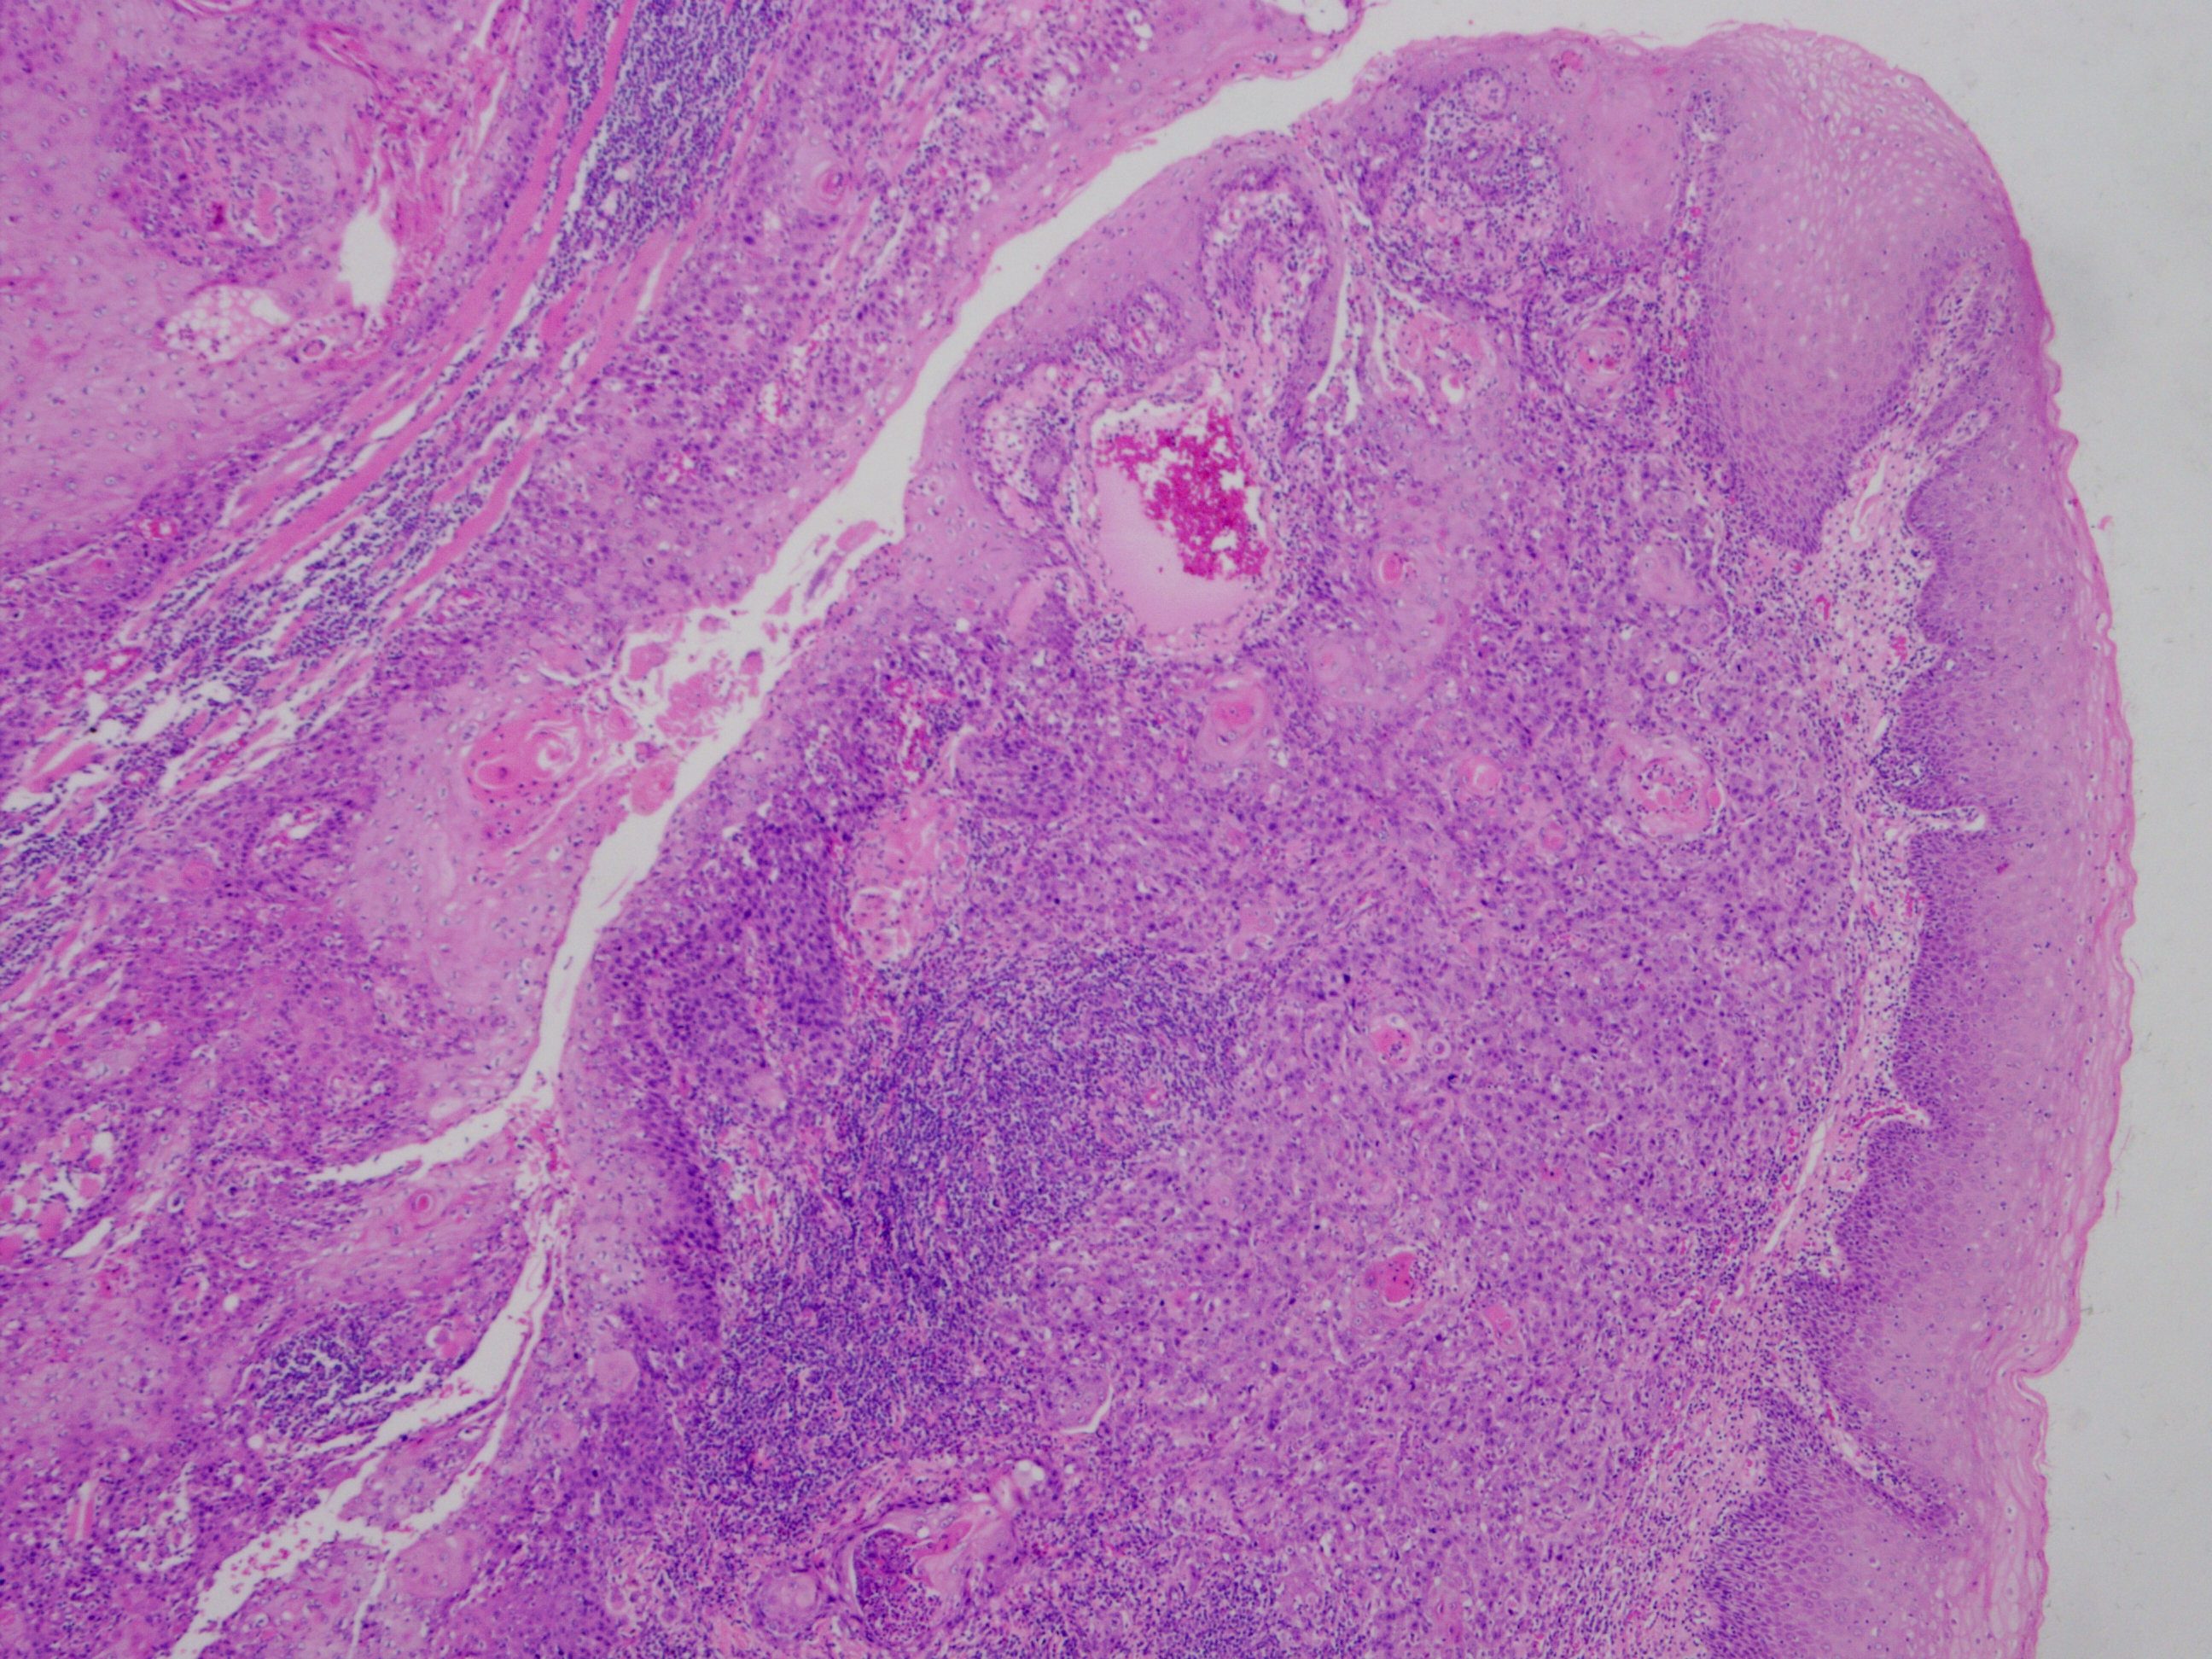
Figure 1. H&E, 4x objective.
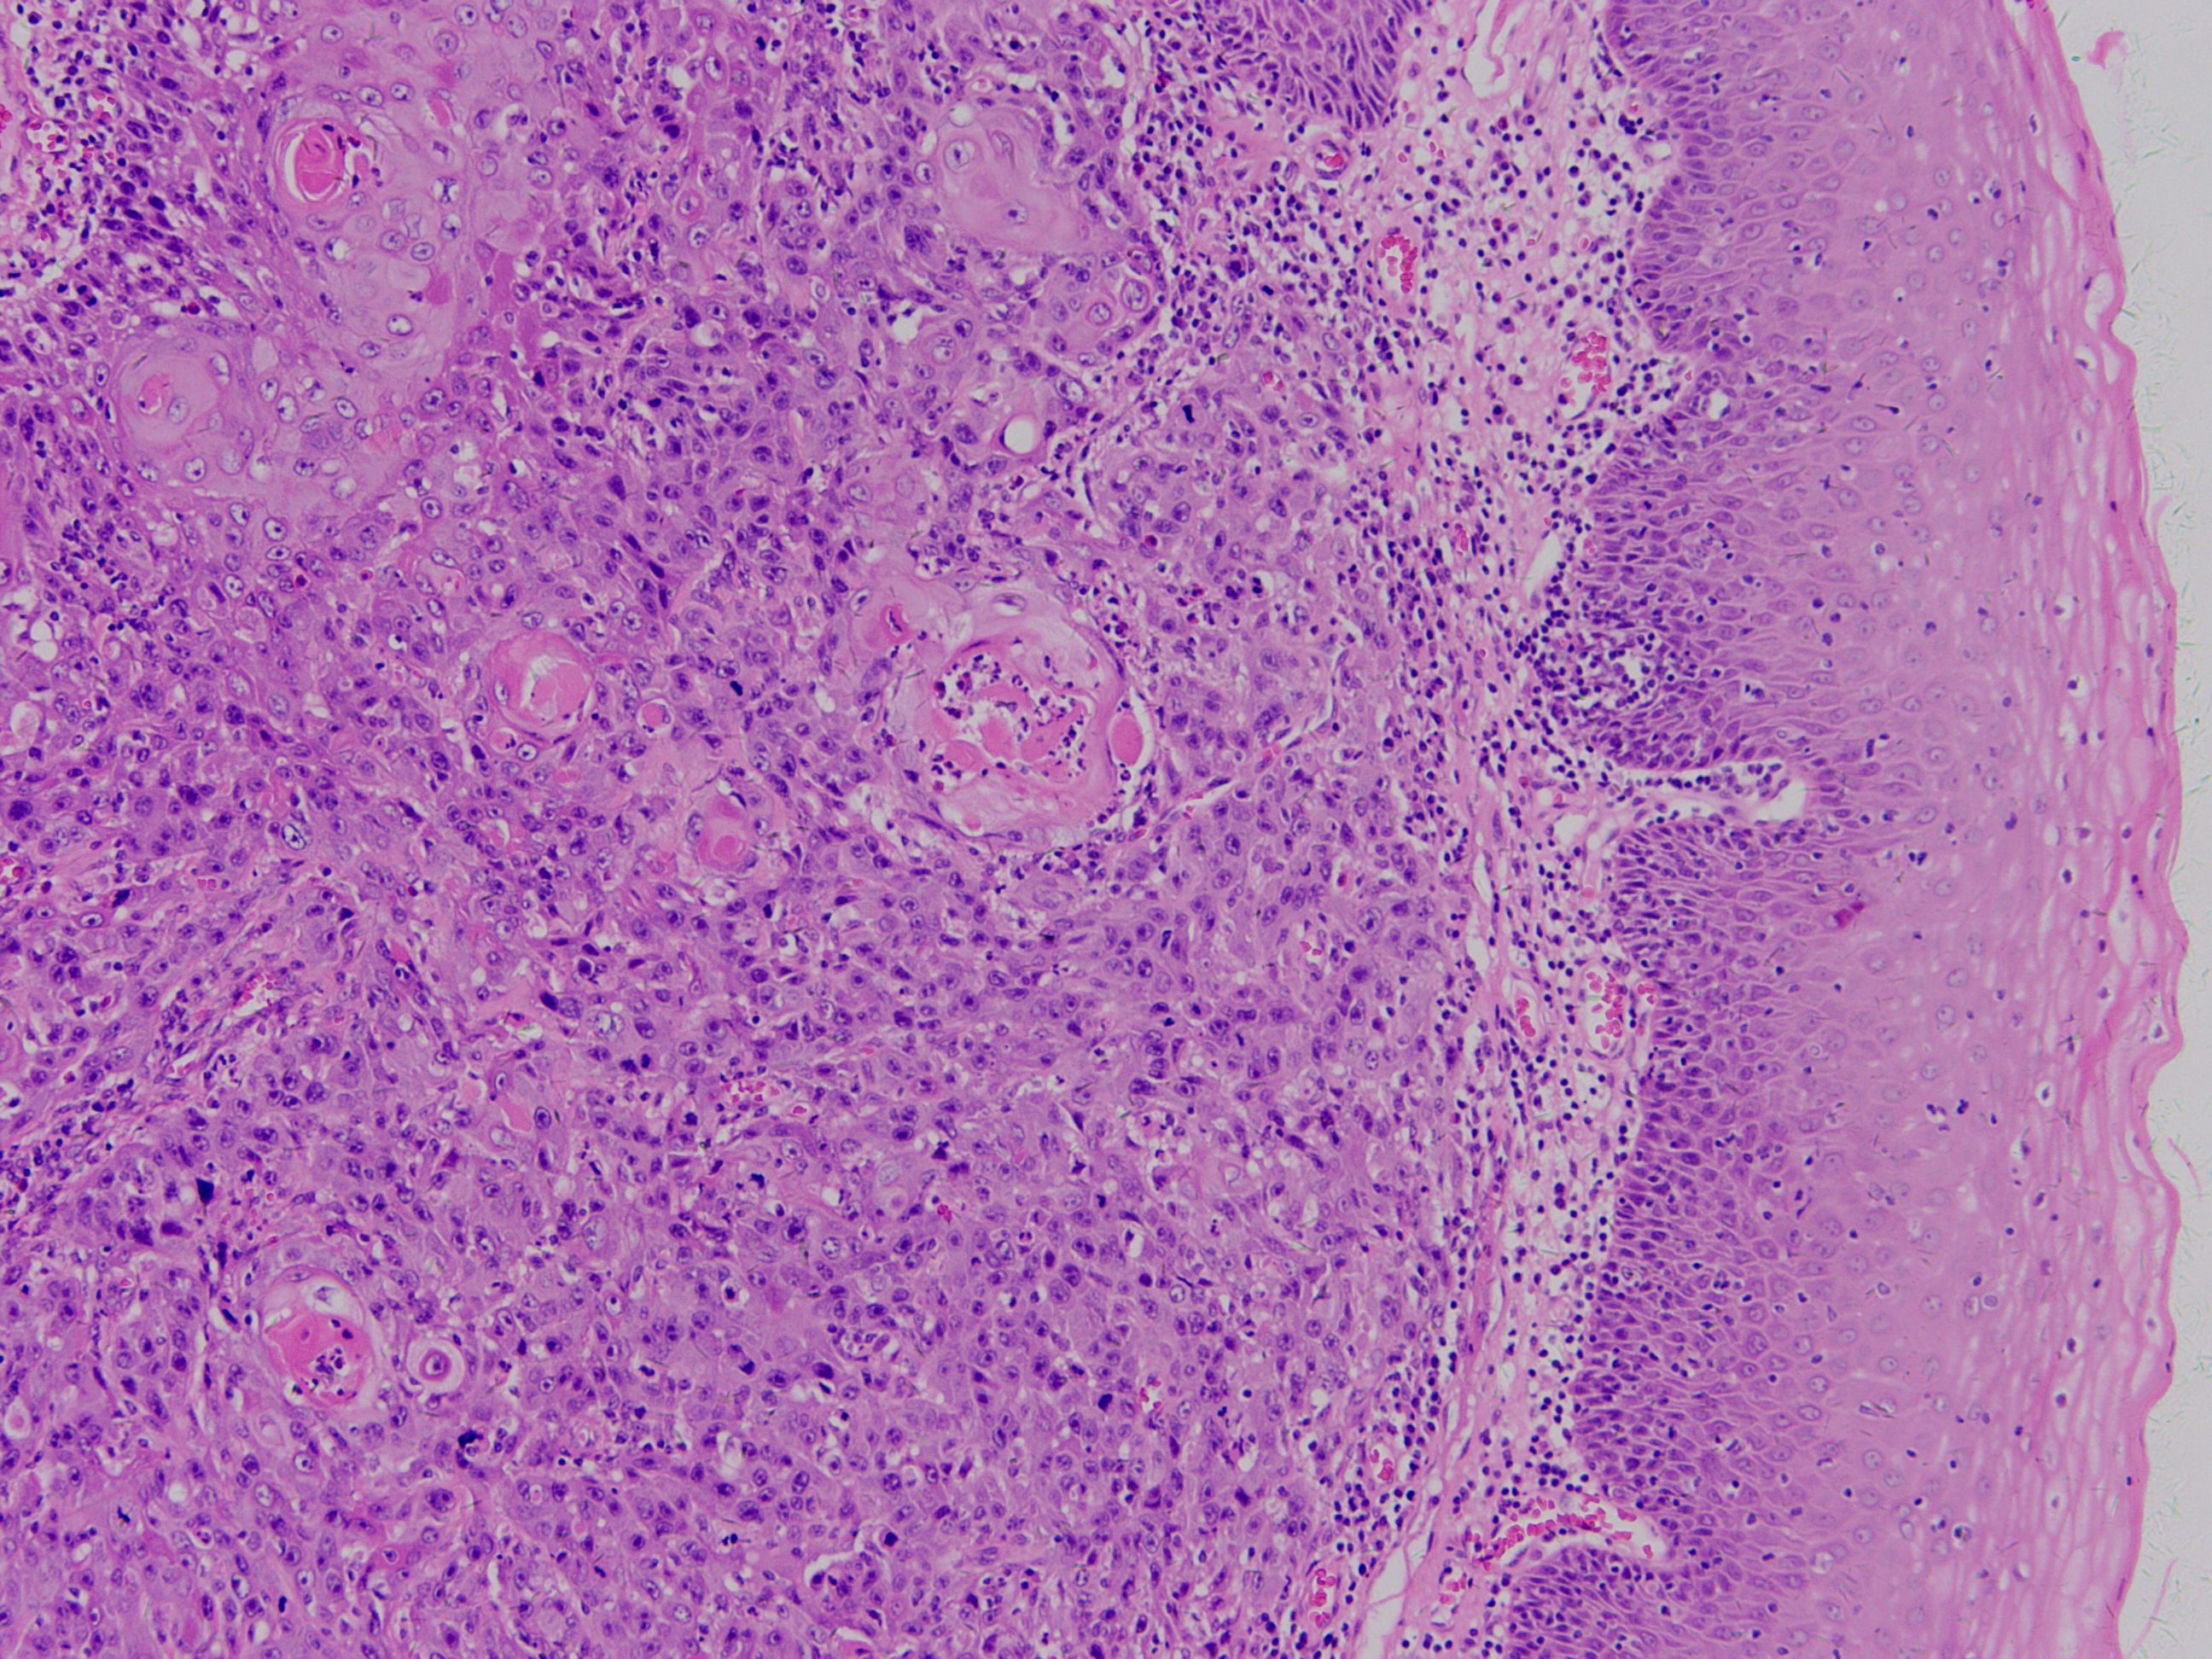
Figure 2. H&E, 10x objective.
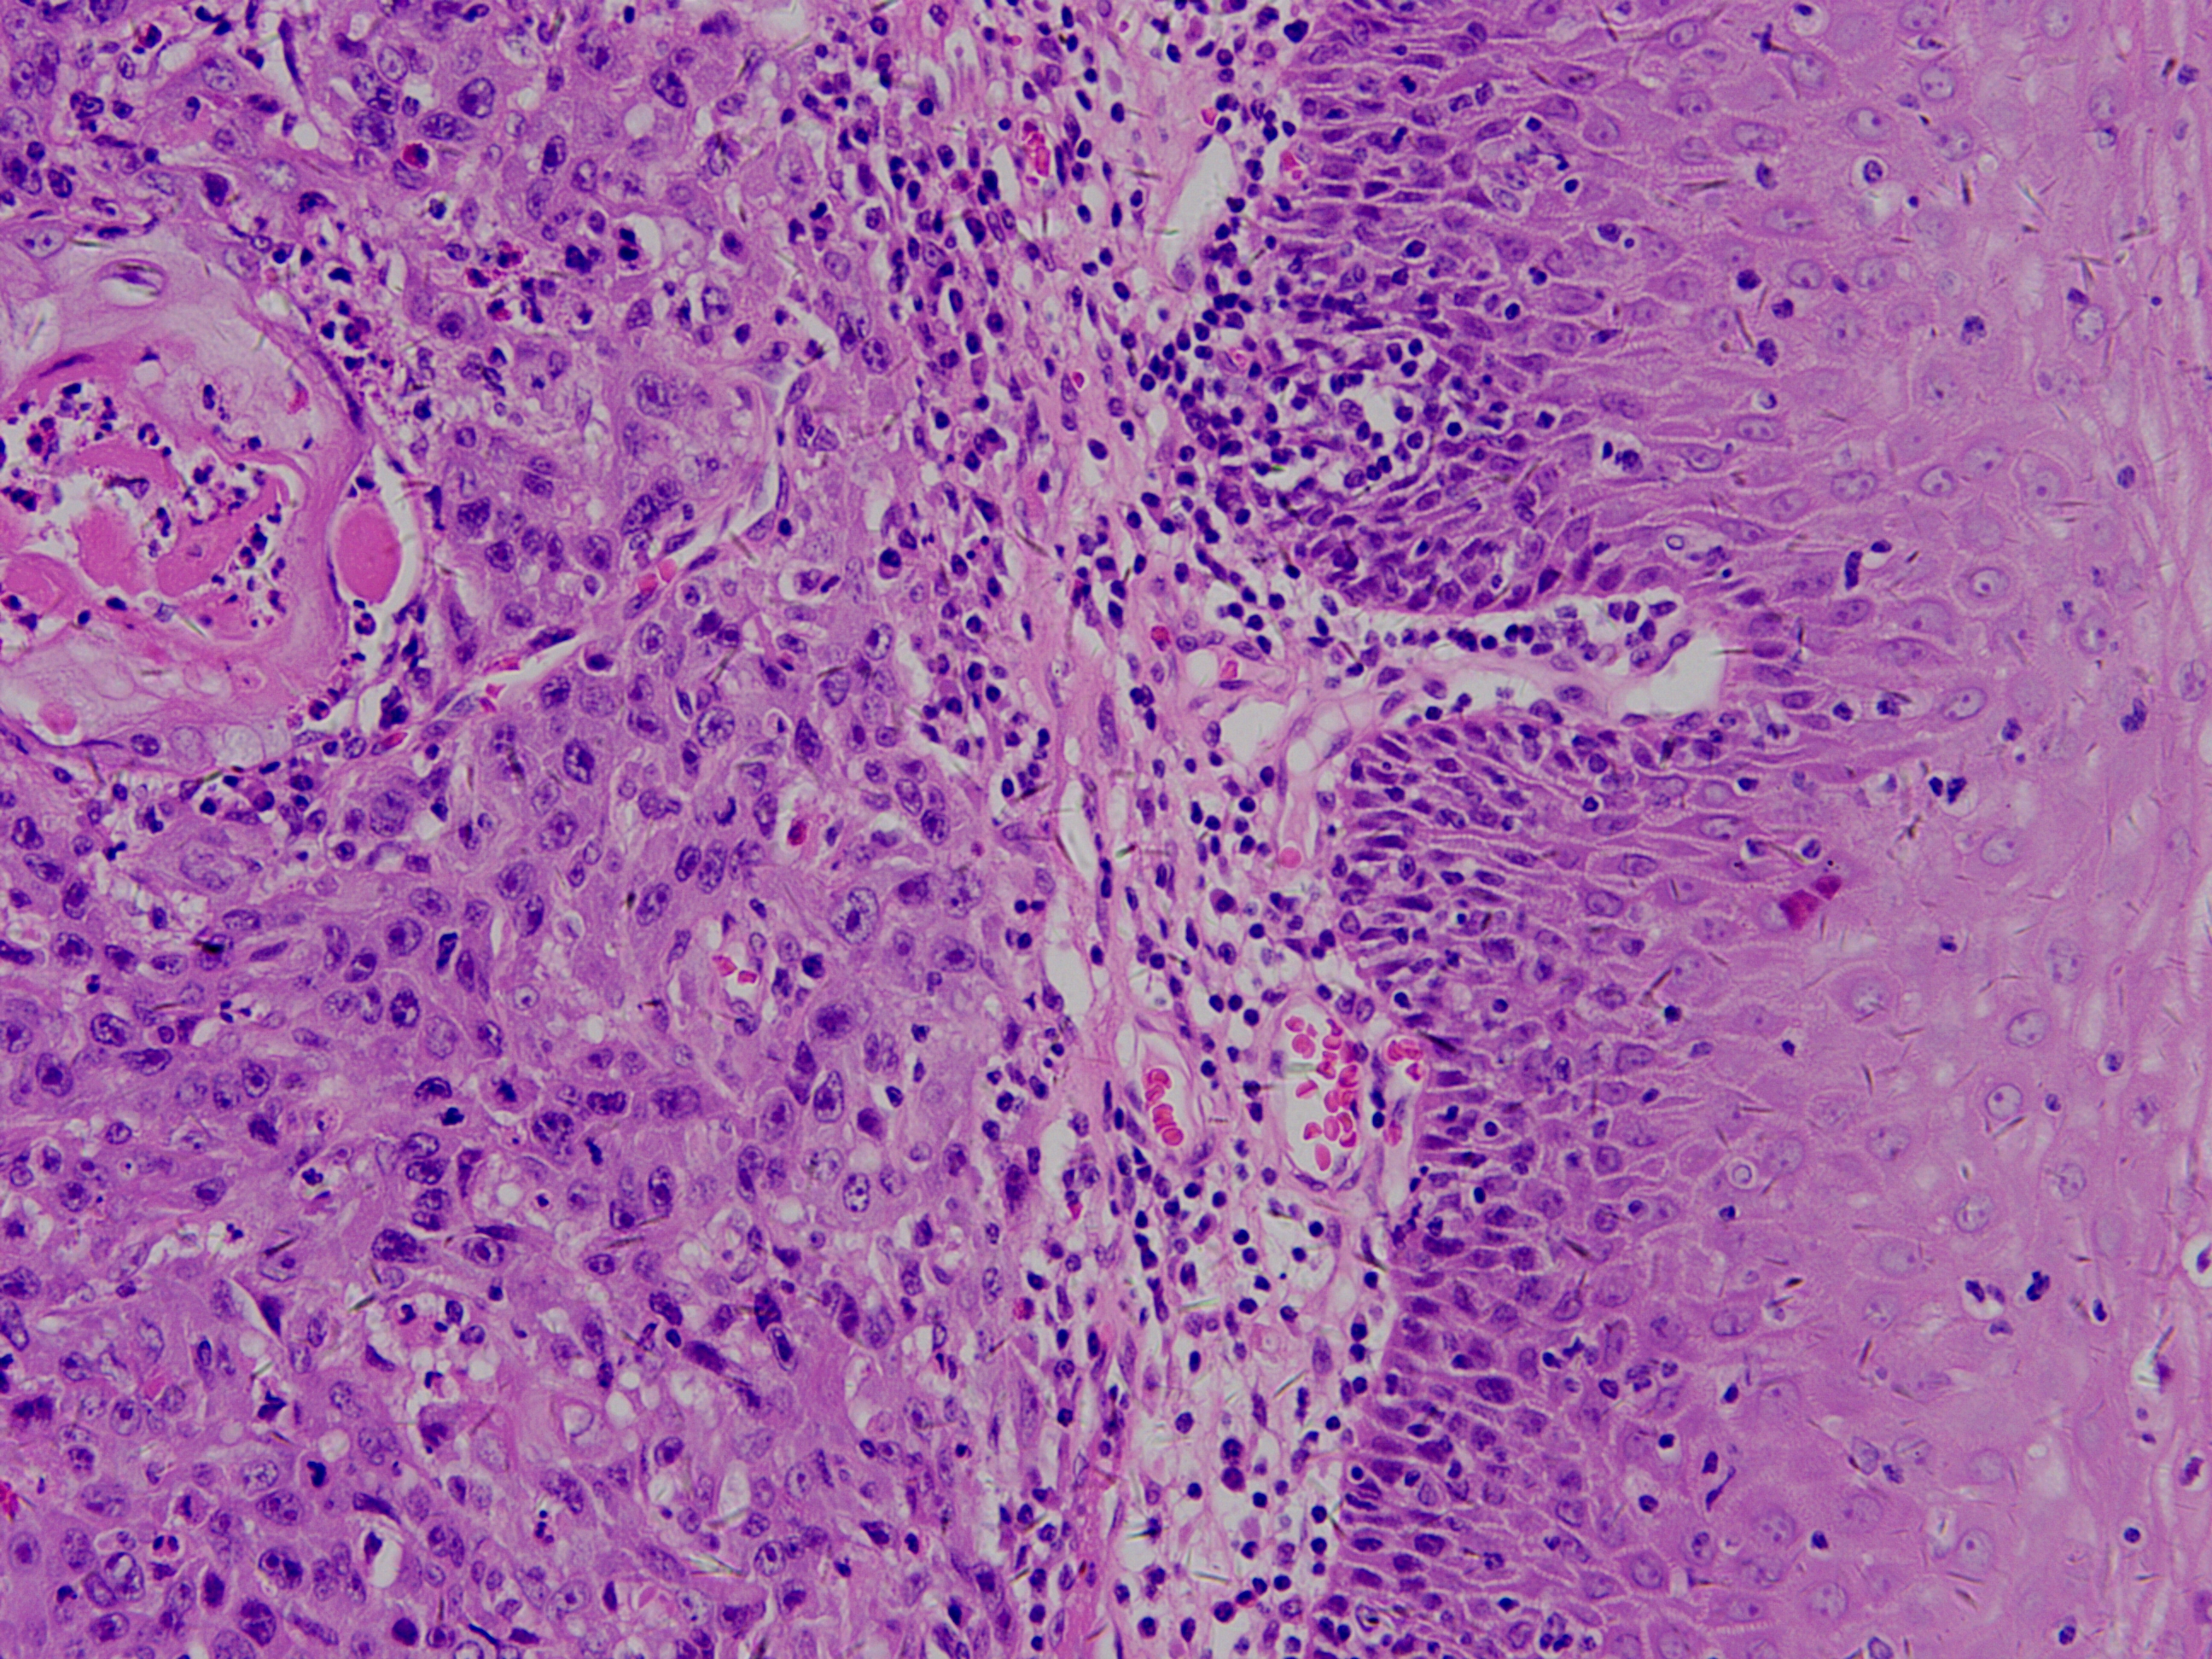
Figure 3. H&E, 20x objective.
H&E-stained tissue from a patient who had surgery for a lesion of the tongue. The photos show the tumor.
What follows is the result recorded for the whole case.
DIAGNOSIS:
Squamous cell carcinoma (SCC), well differentiated.